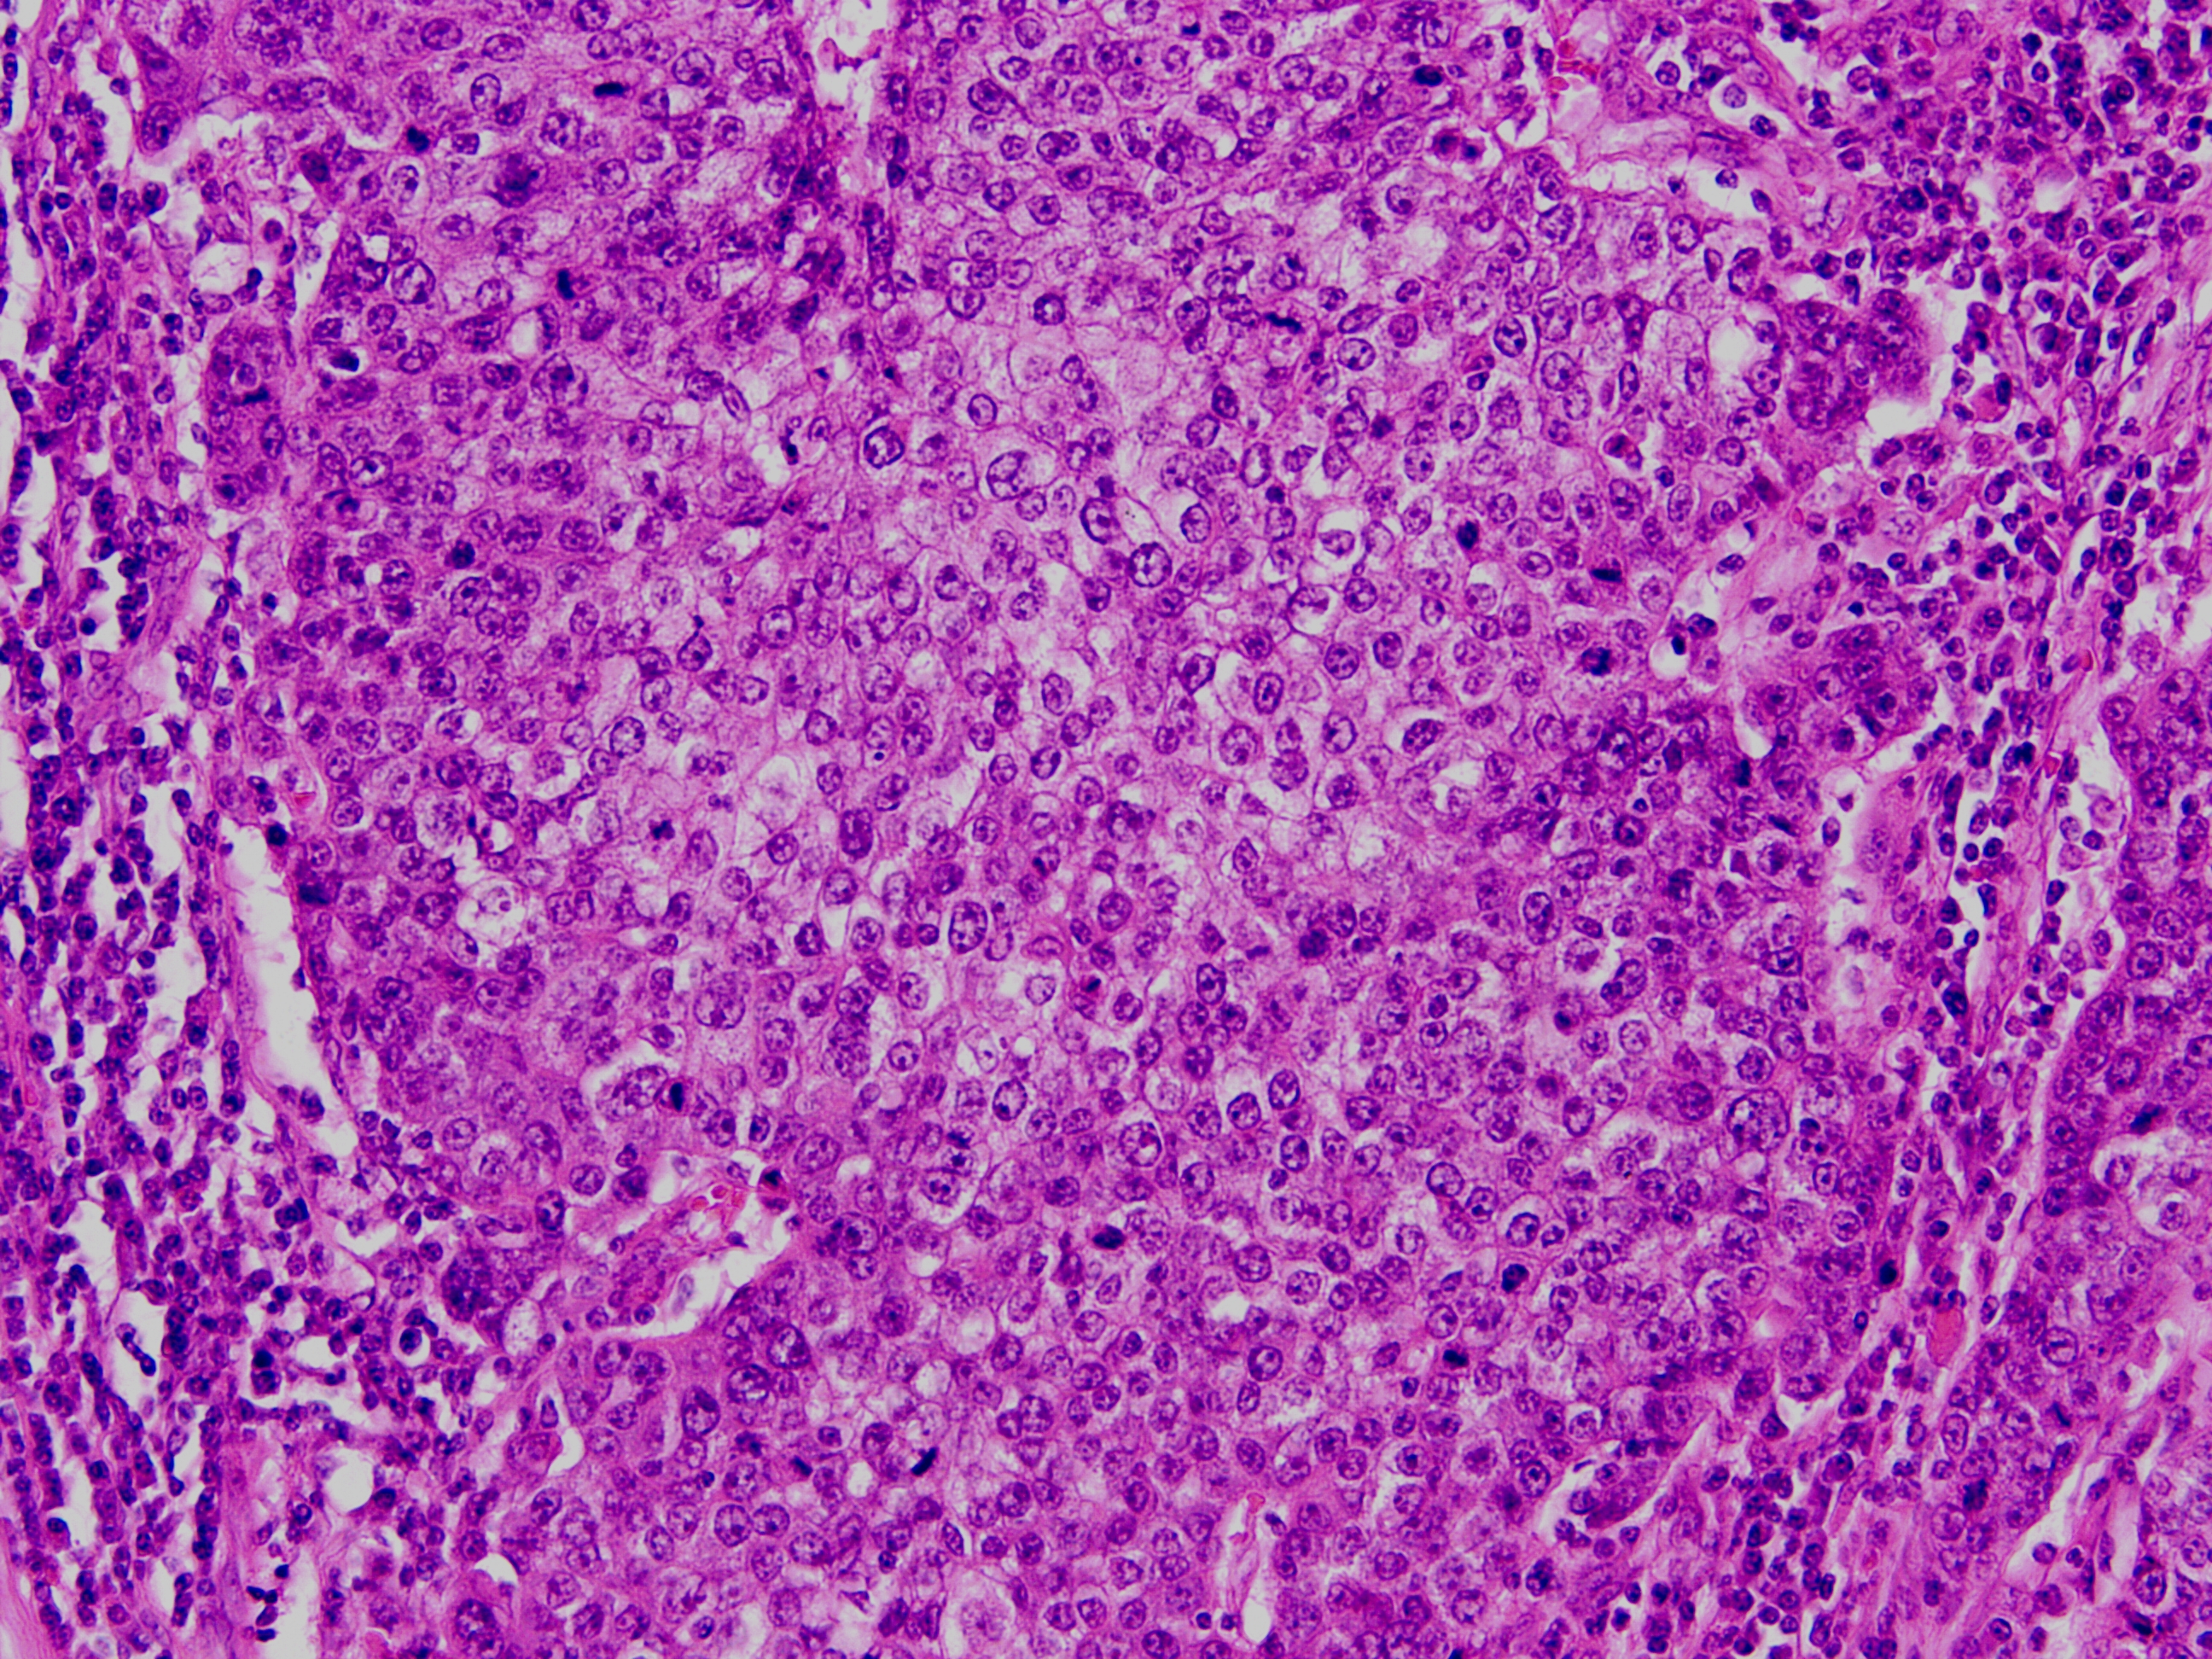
Image 1: H&E stain, original magnification x200.
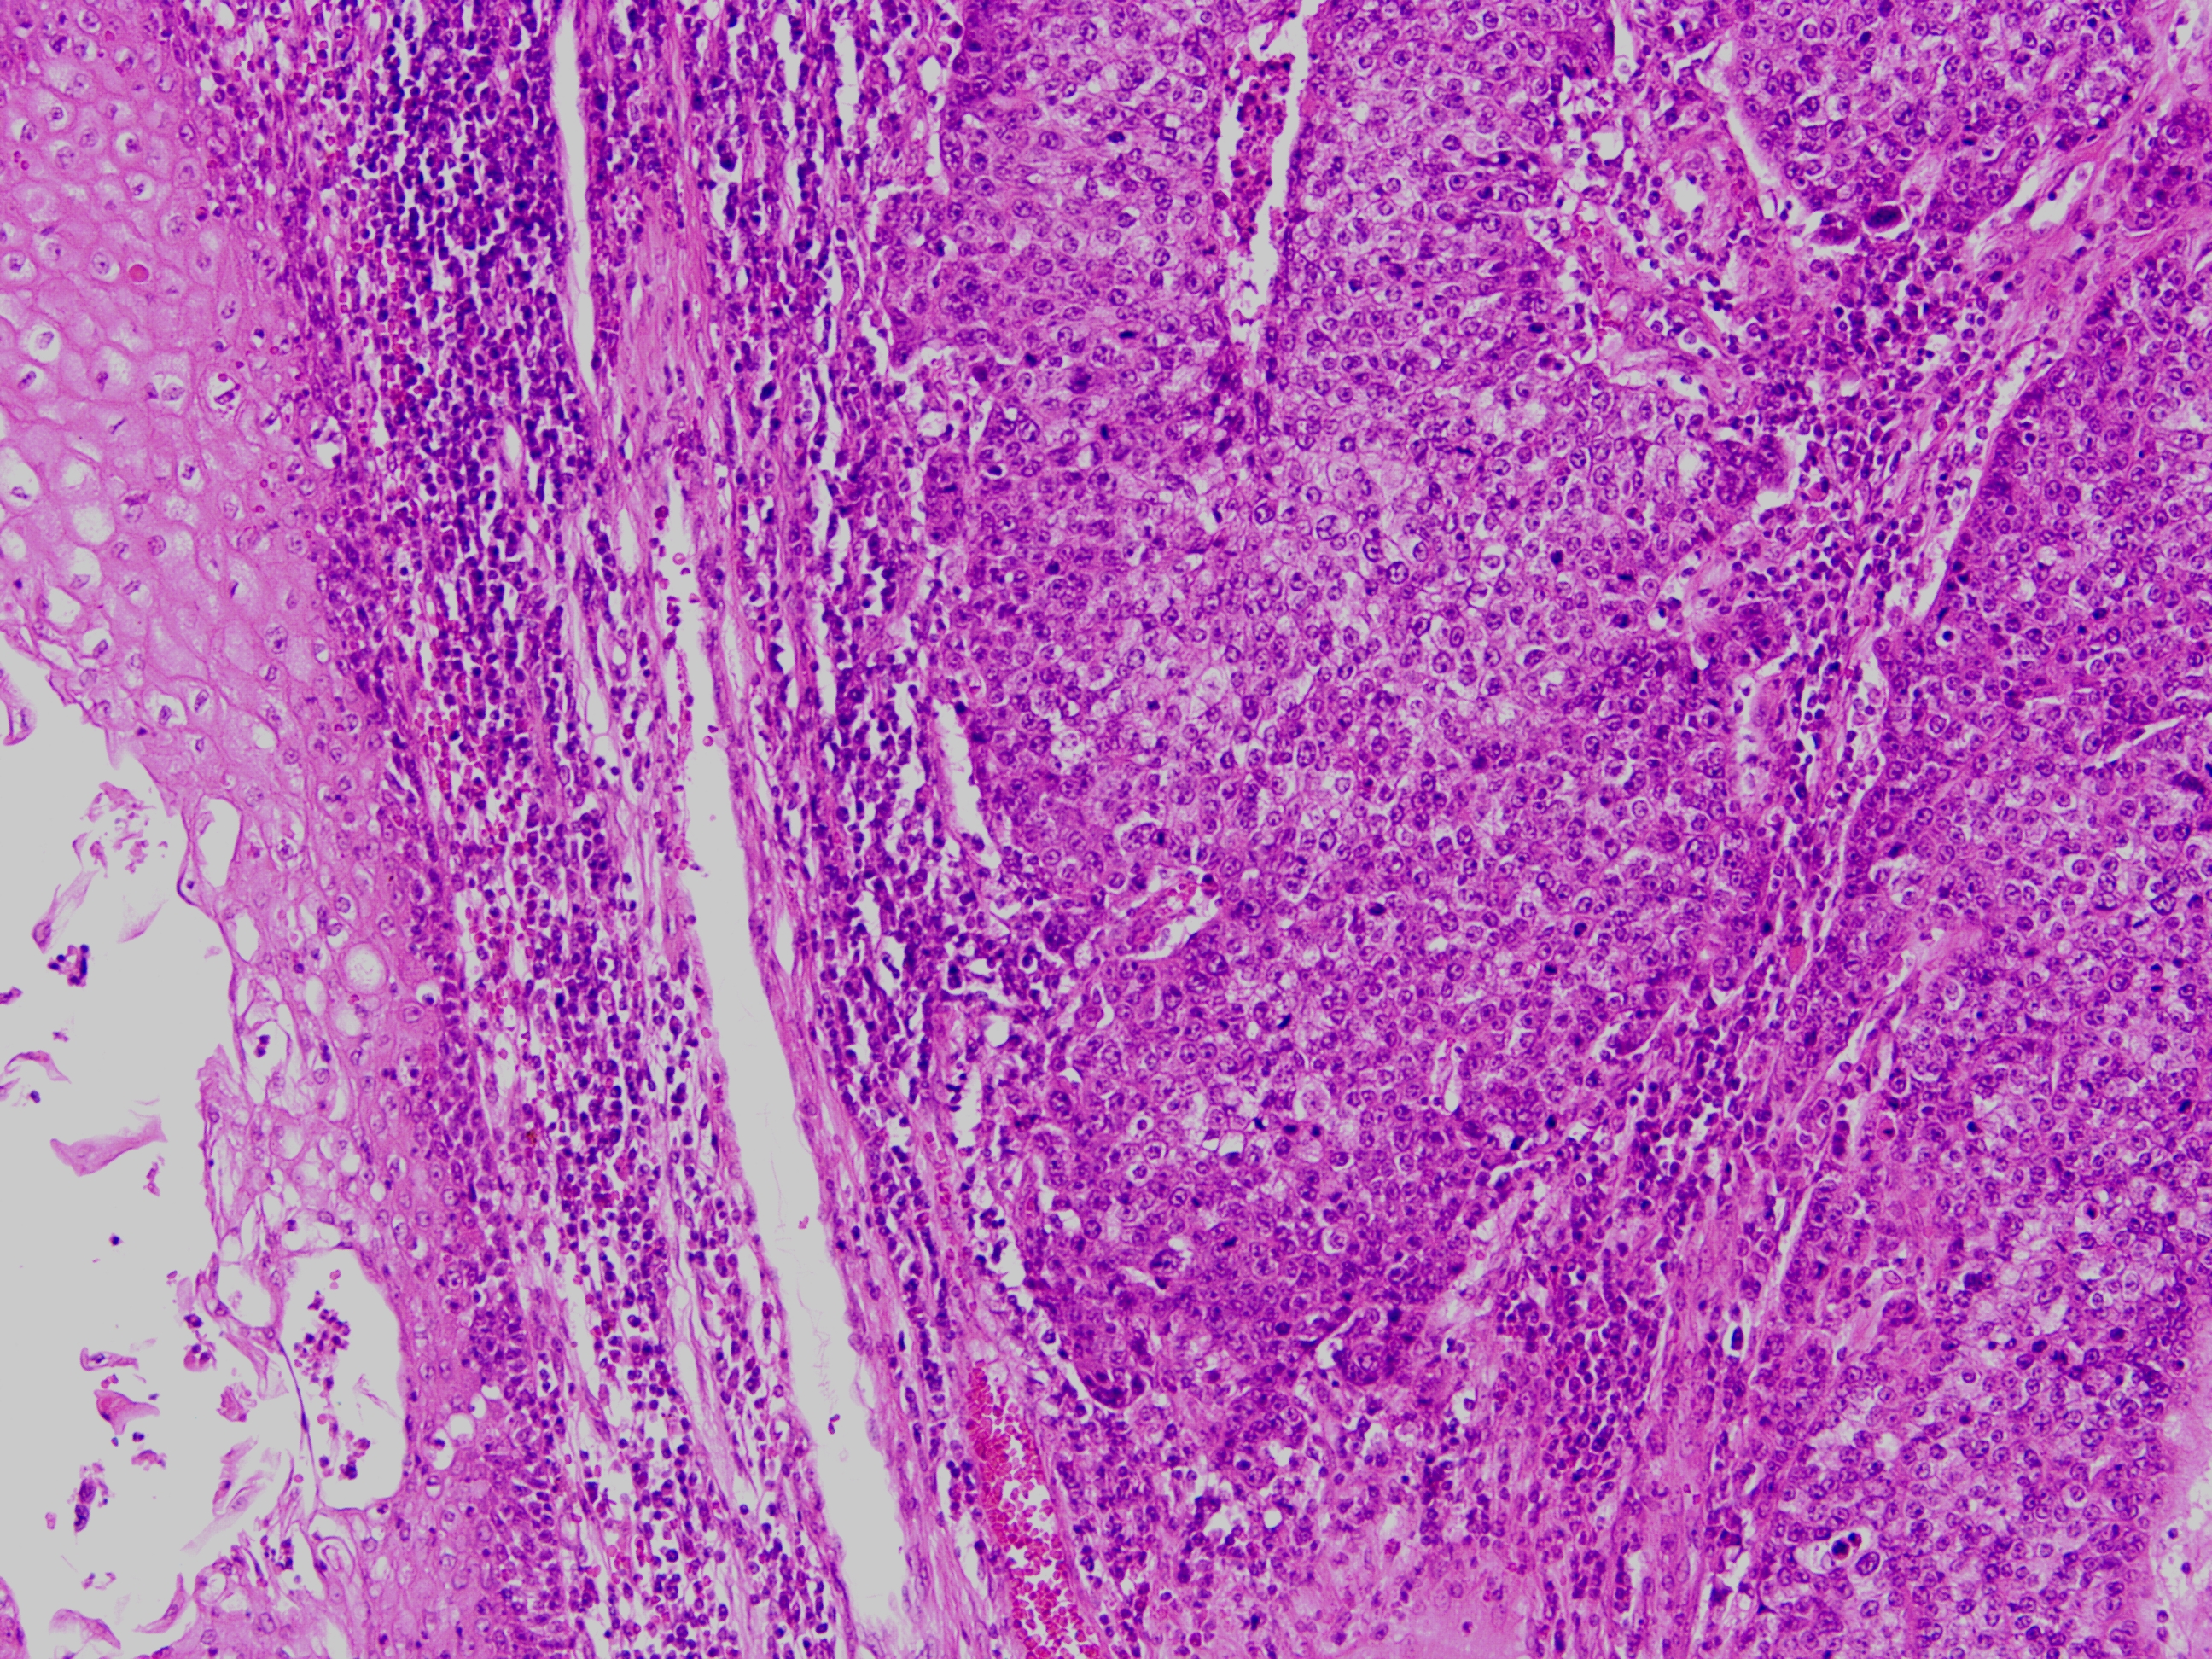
Image 2: H&E stain, original magnification x100.
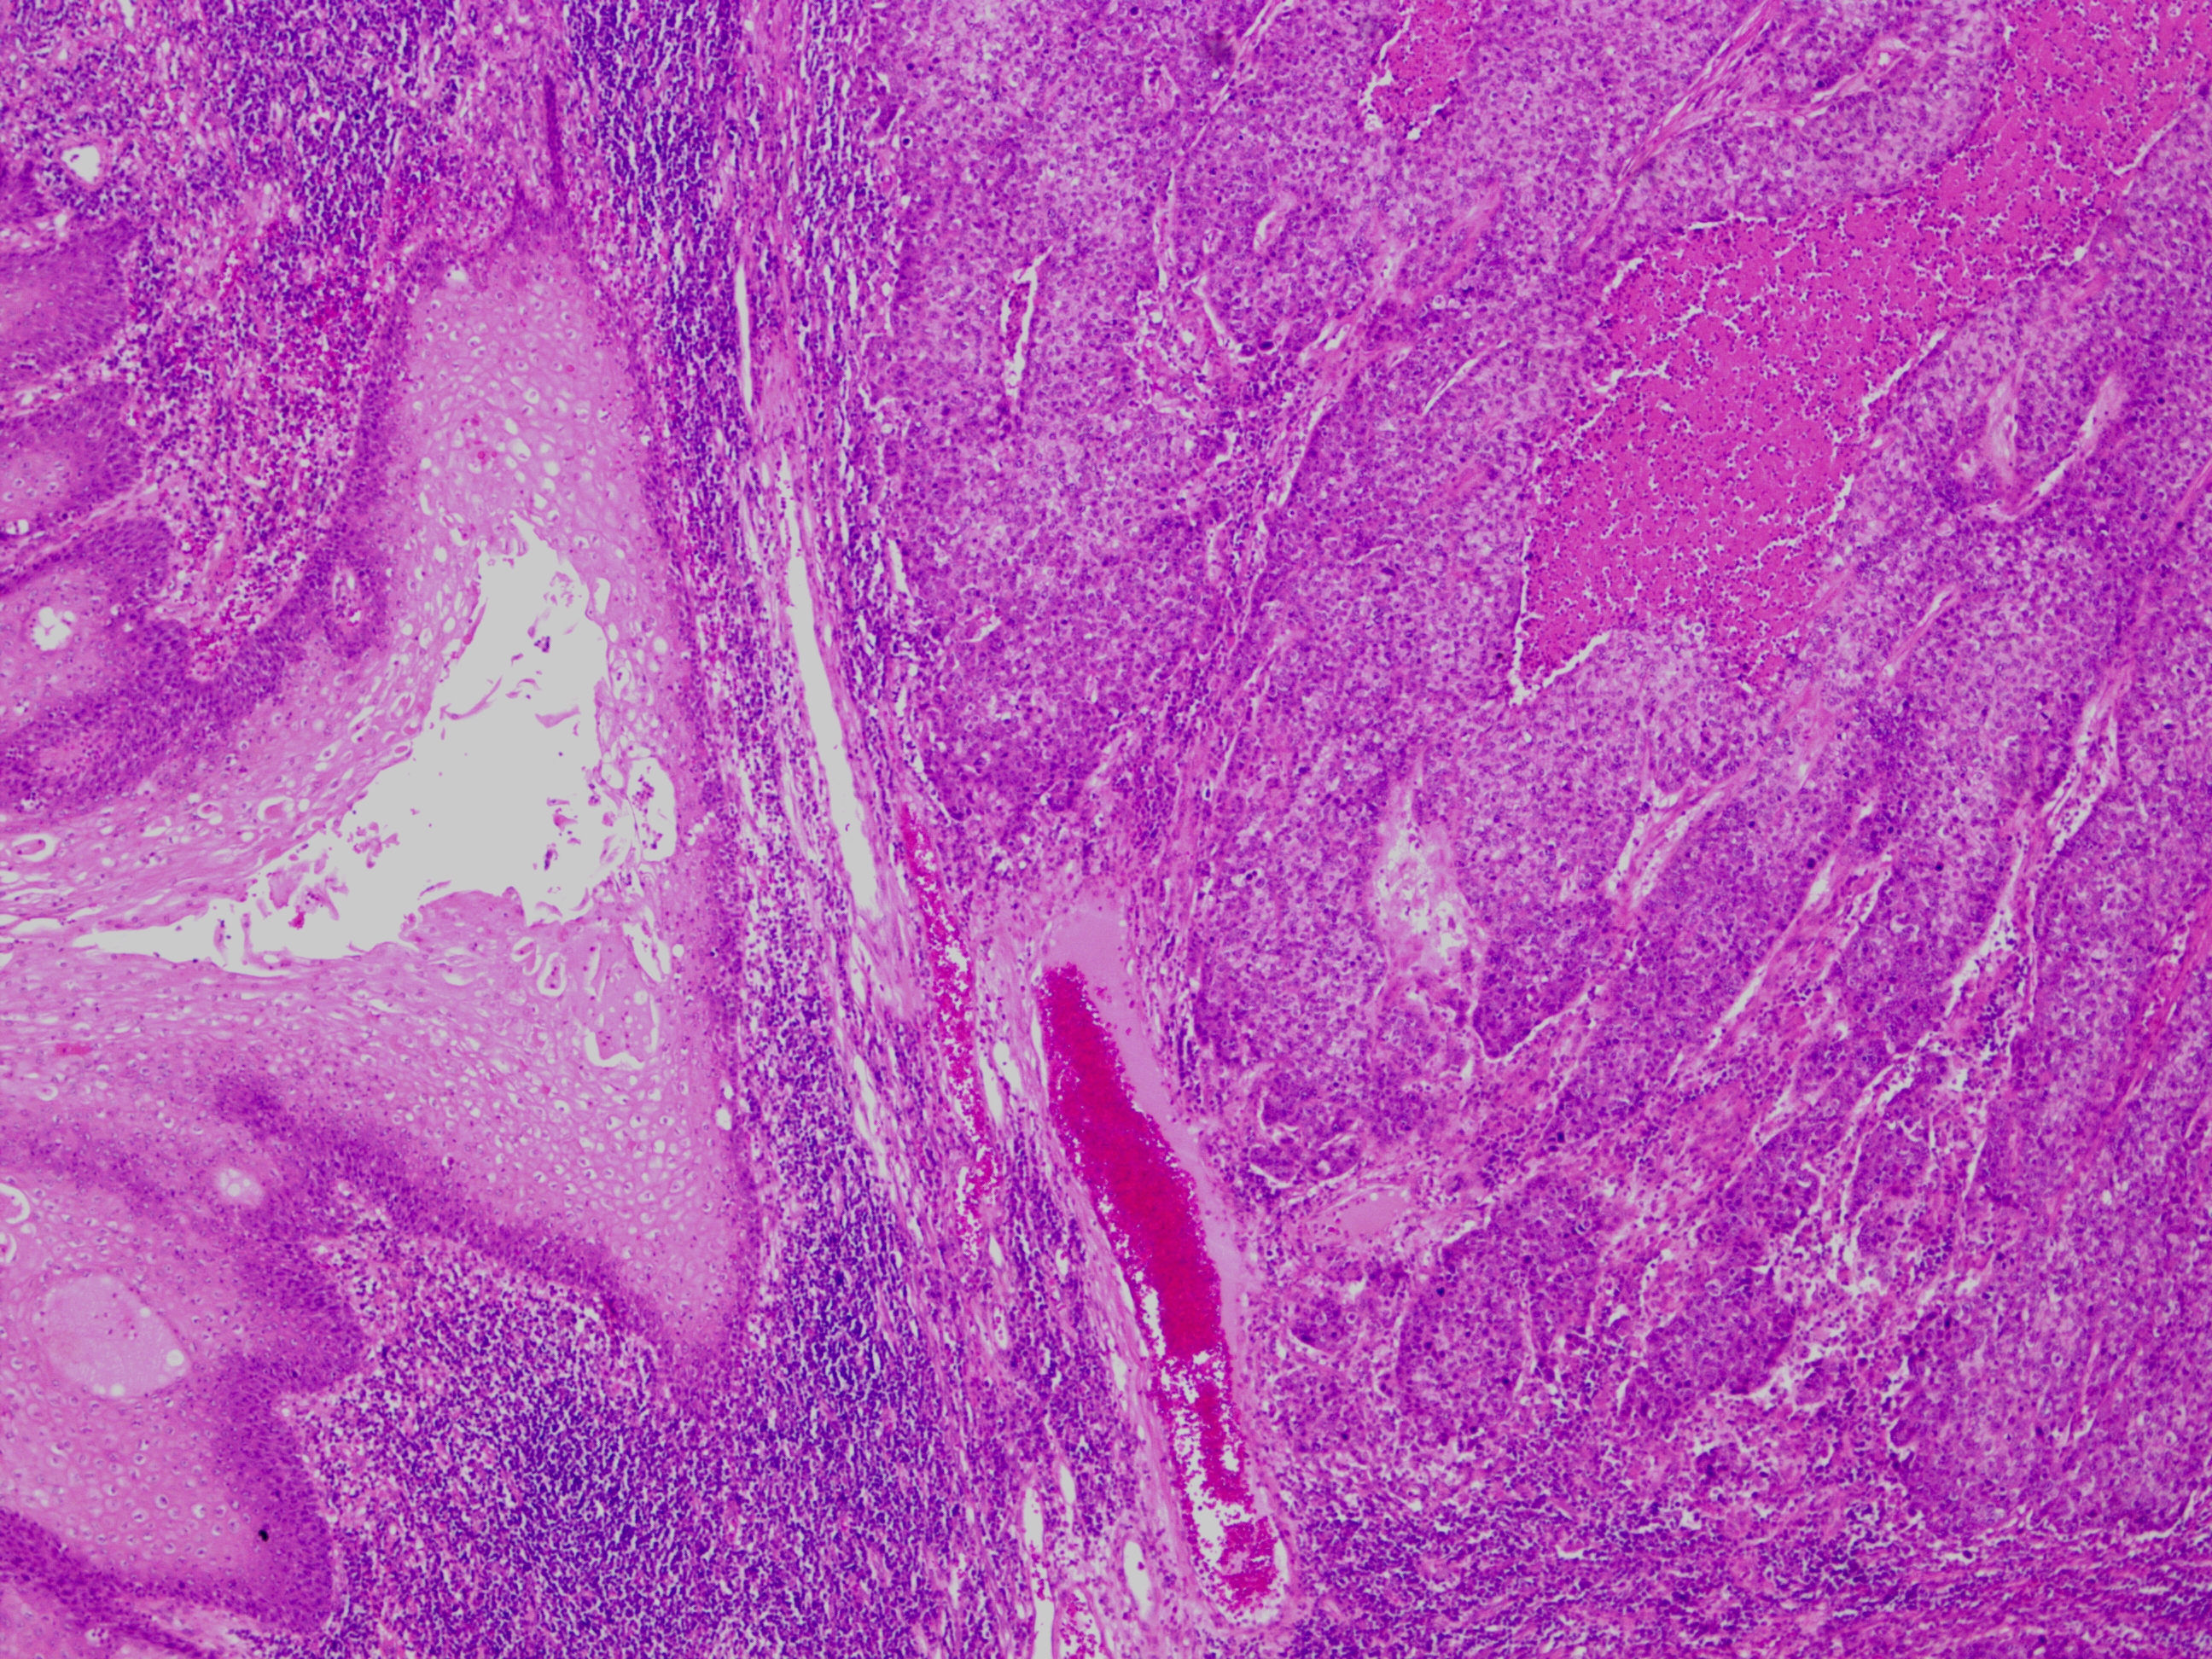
Image 3: H&E stain, original magnification x40.
Three microscope photos: a lesion removed from the oropharynx or palate, stained with H&E, showing the lesion.
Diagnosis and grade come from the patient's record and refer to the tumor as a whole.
Diagnosis: squamous cell carcinoma
Differentiation: poorly differentiated